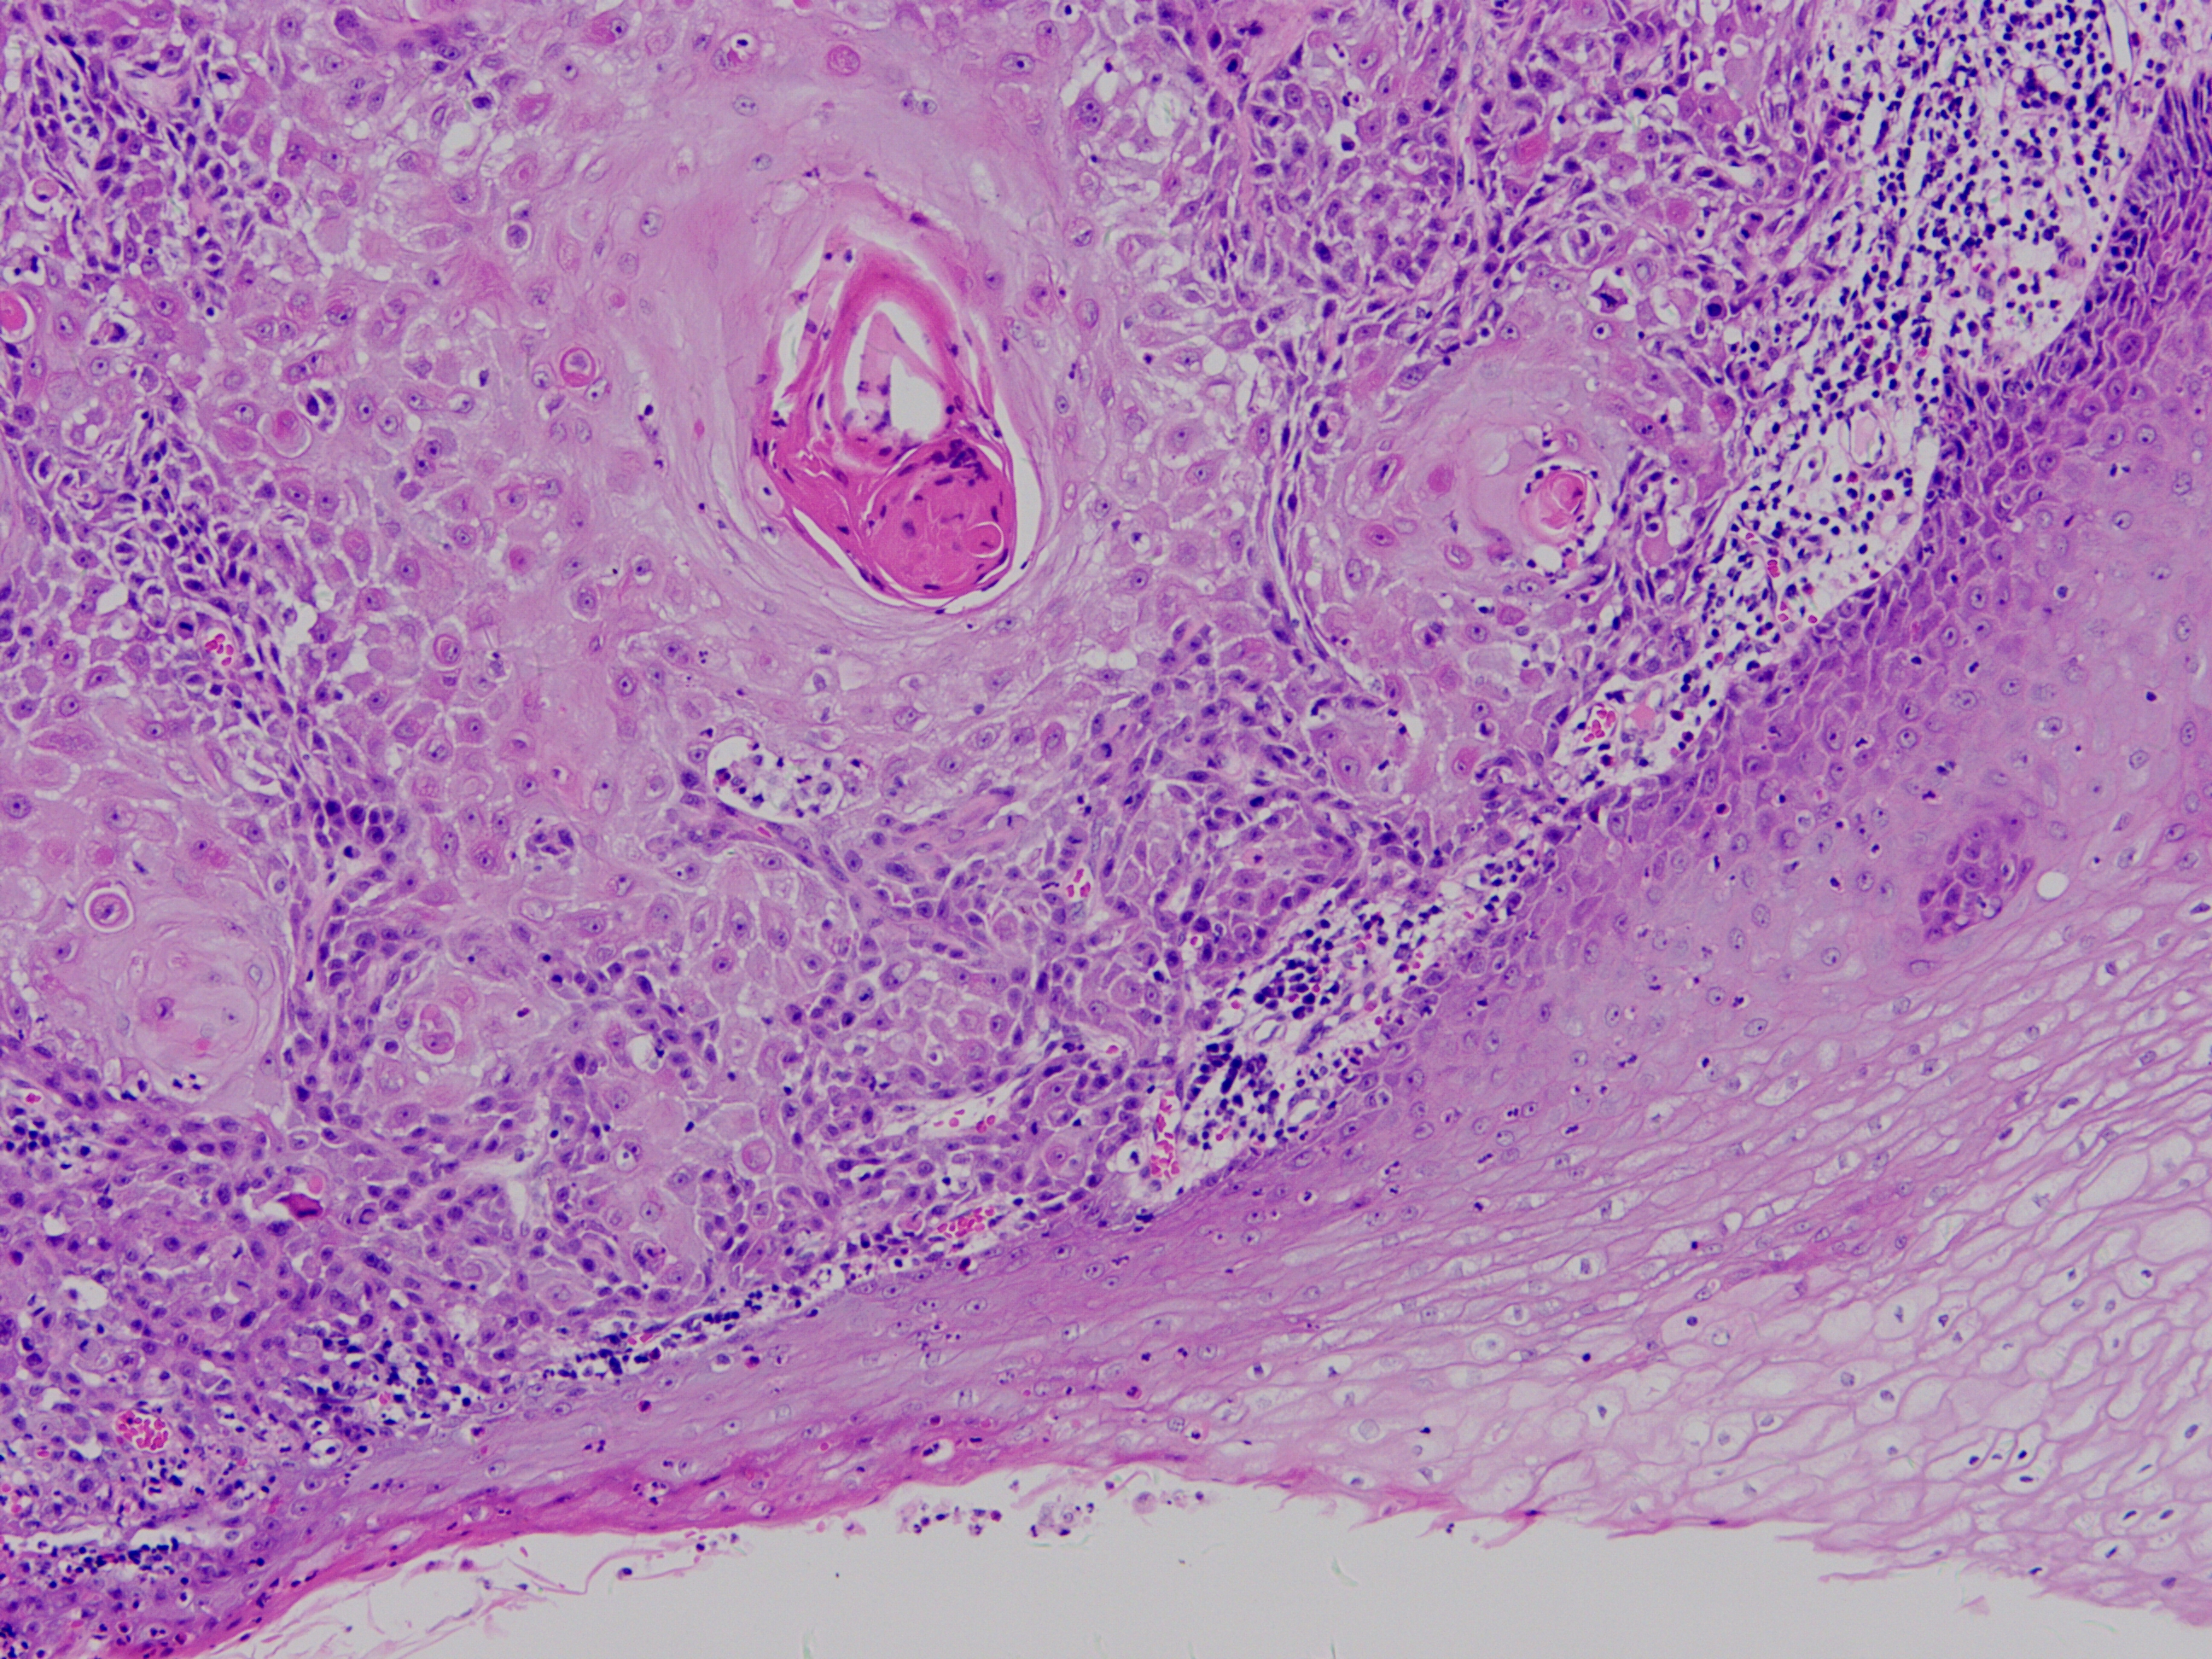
View 1: original magnification x100.
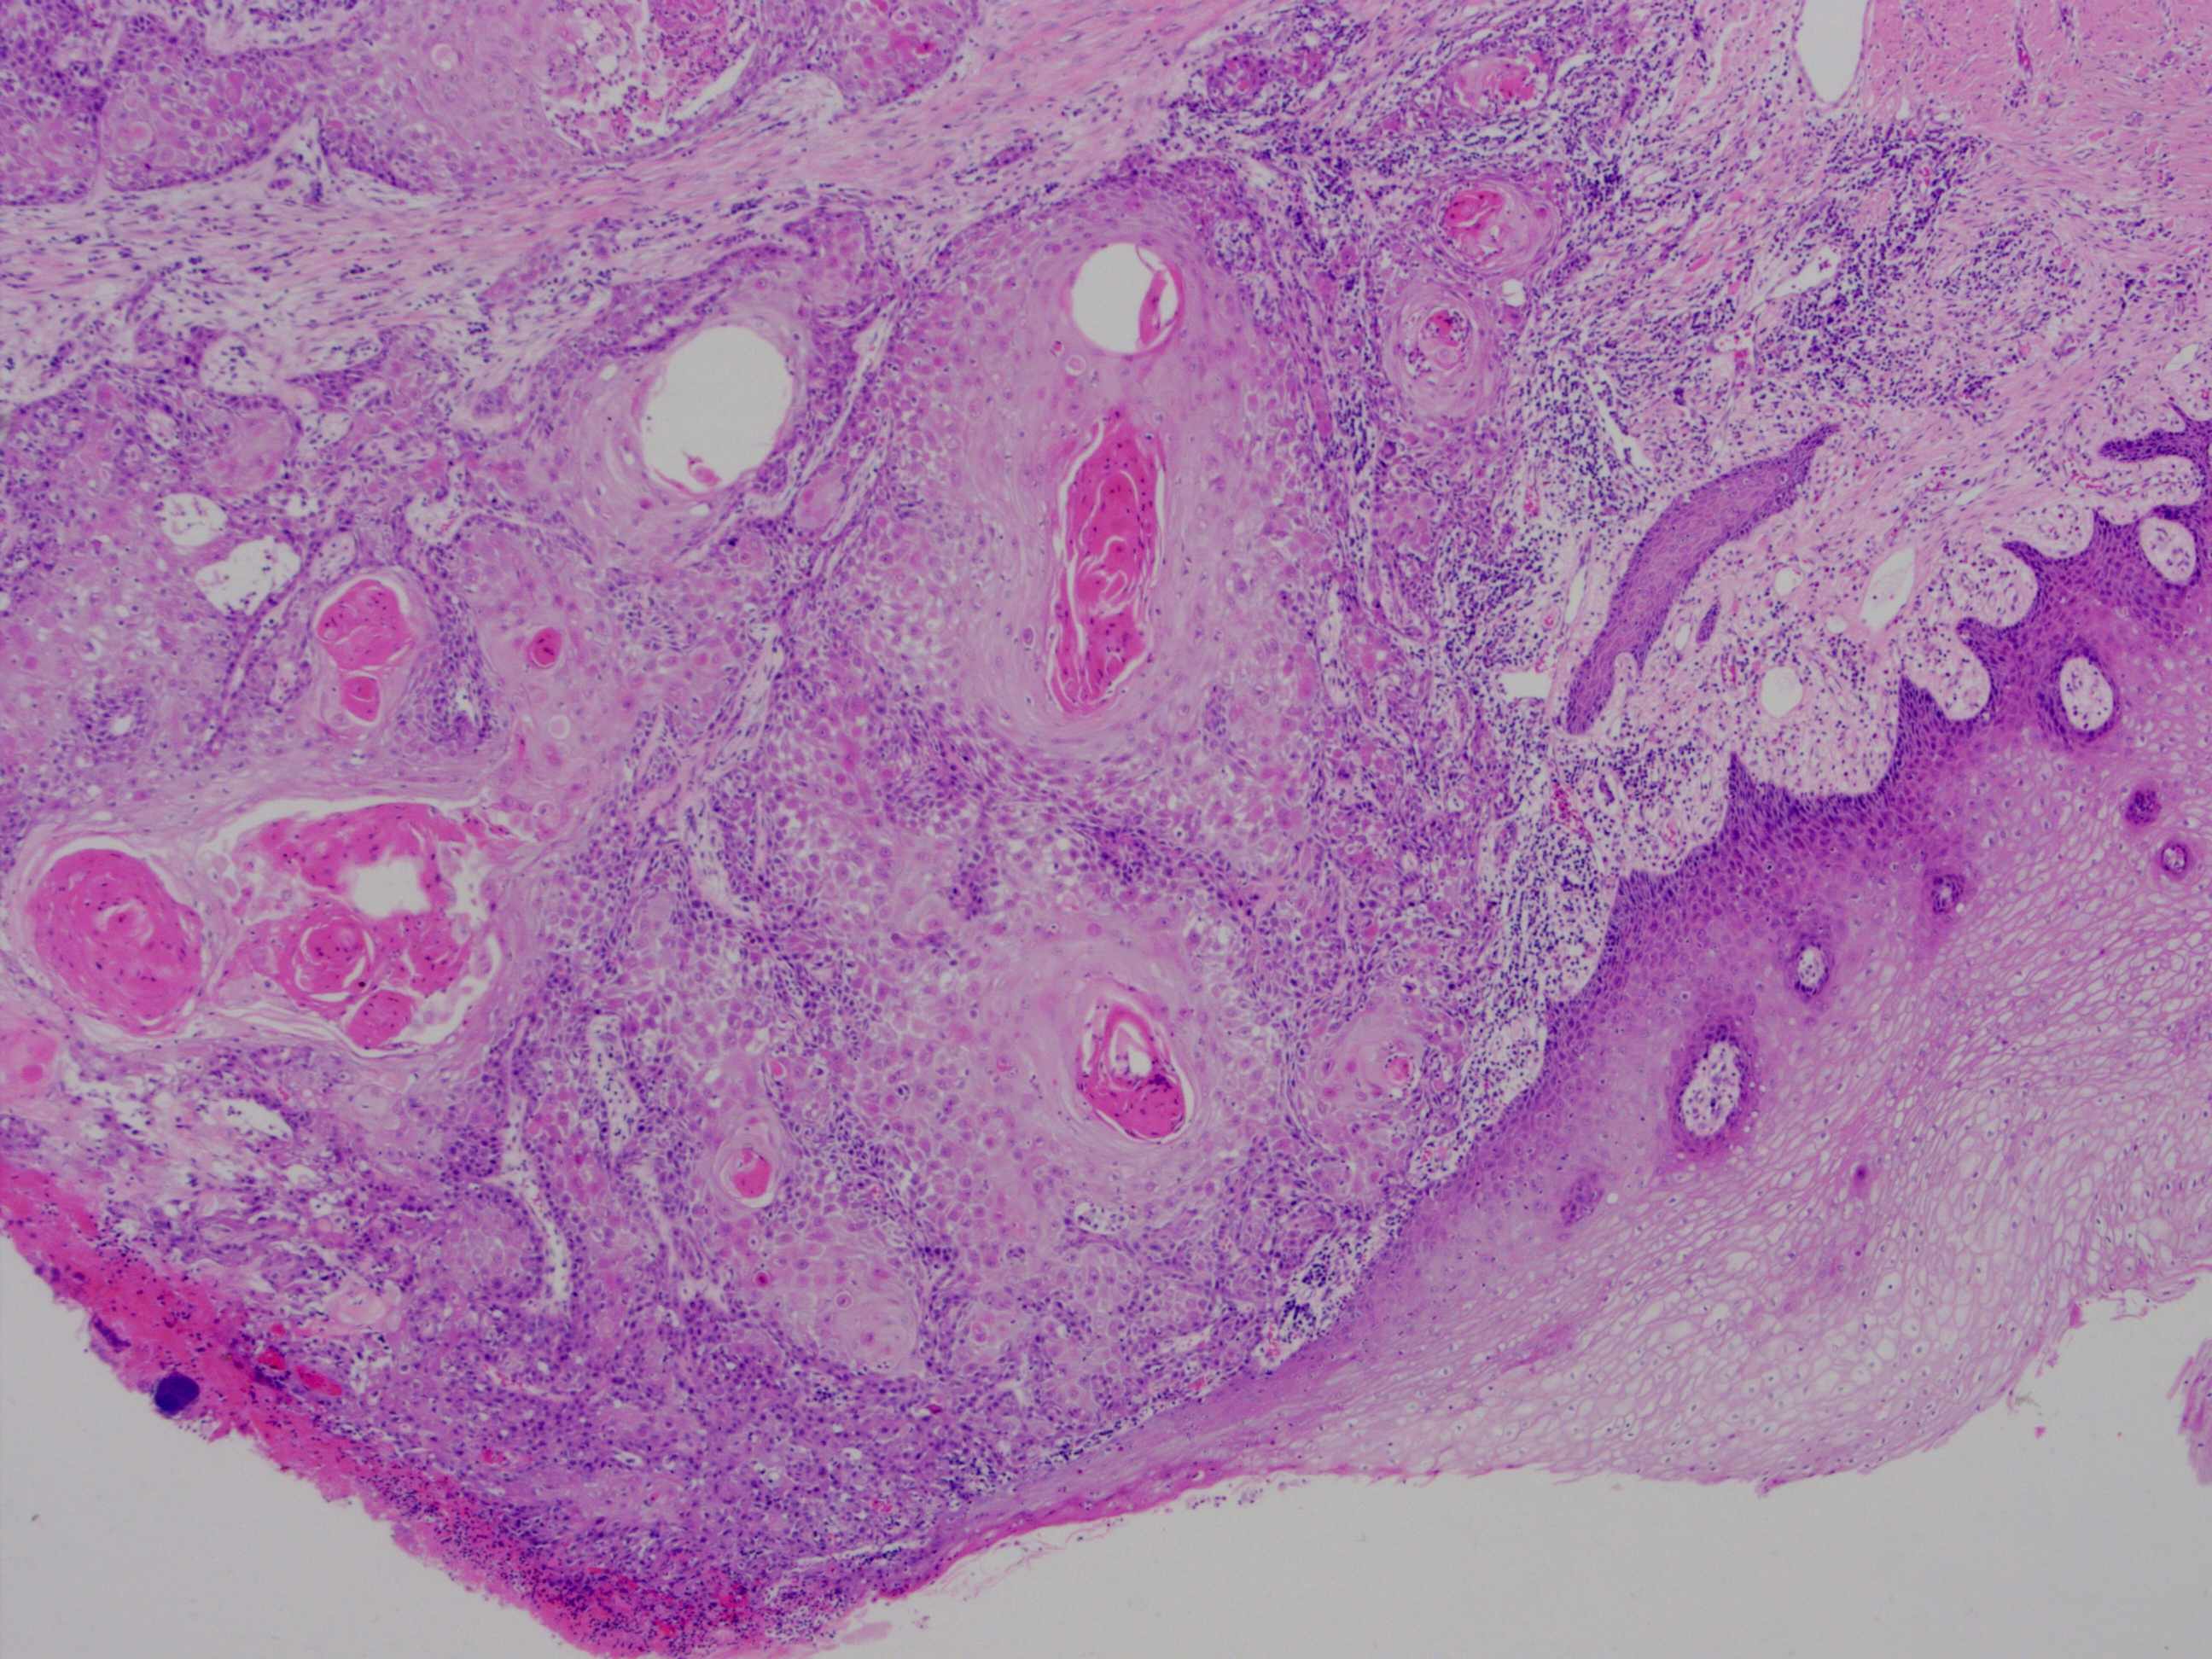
View 2: original magnification x40.
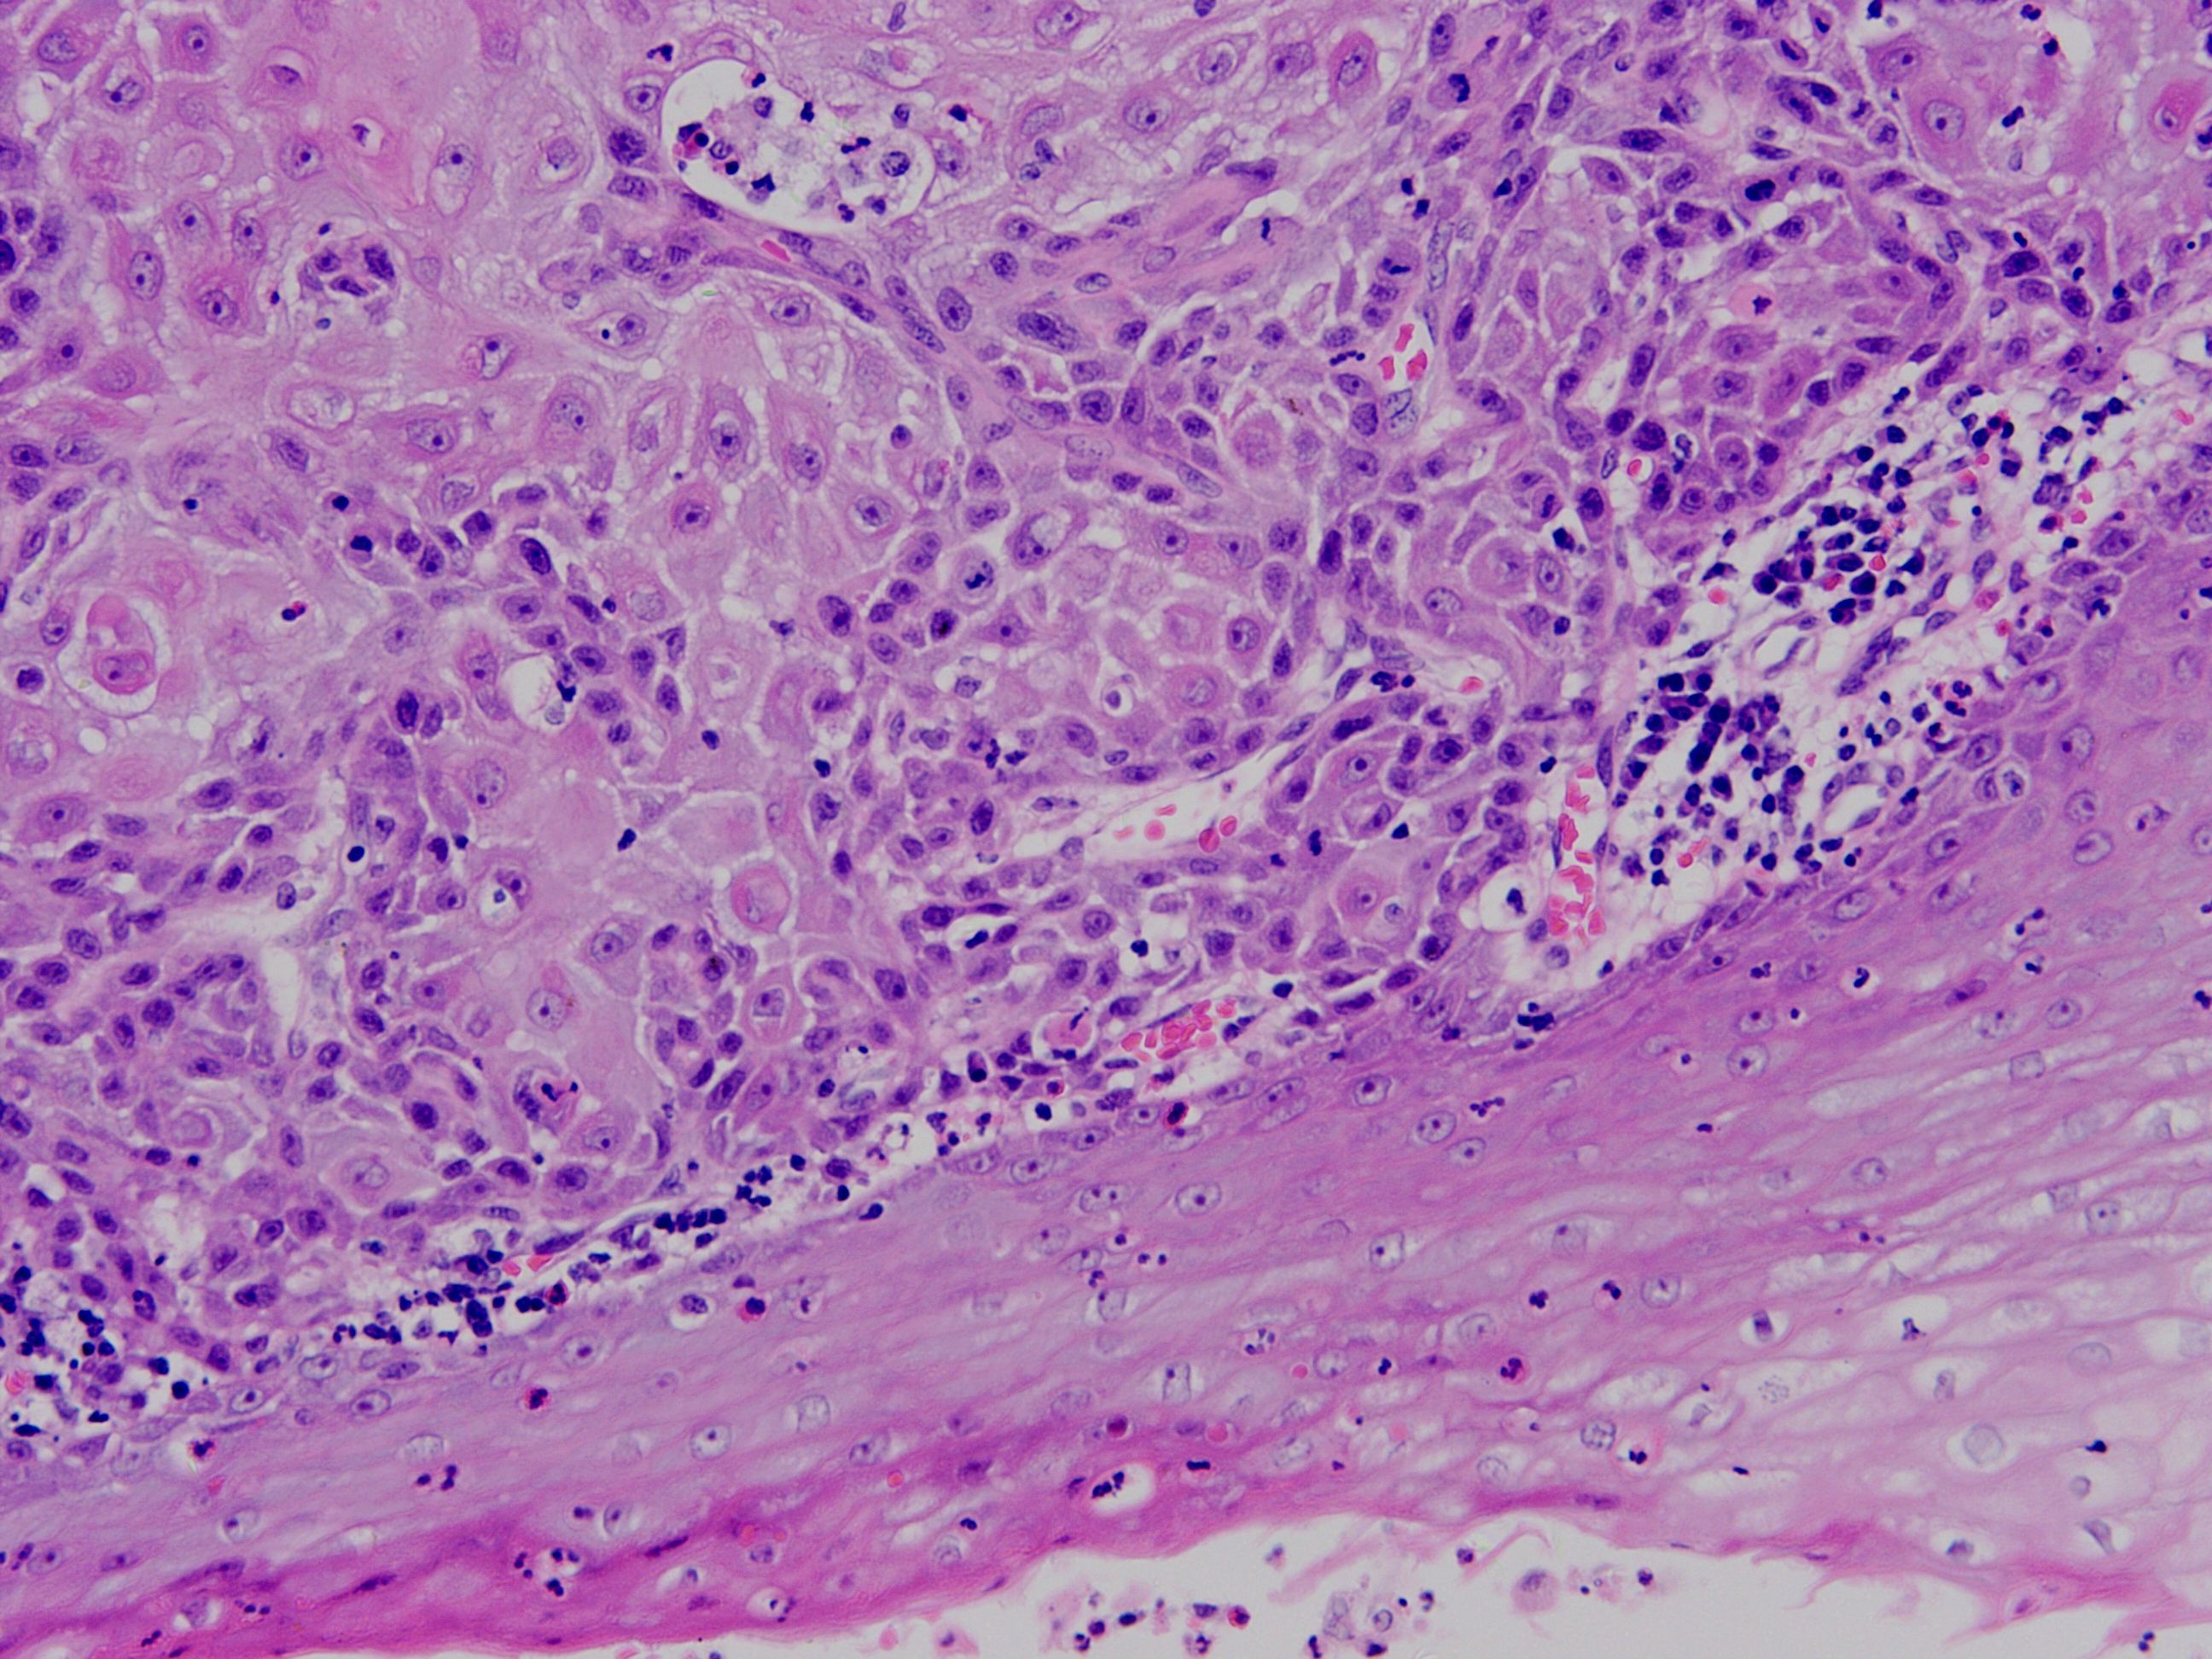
View 3: original magnification x200.
H&E section from the gingiva or jaw showing the lesion.
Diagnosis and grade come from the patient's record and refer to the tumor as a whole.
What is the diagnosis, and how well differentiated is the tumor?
Moderately differentiated oral squamous cell carcinoma.